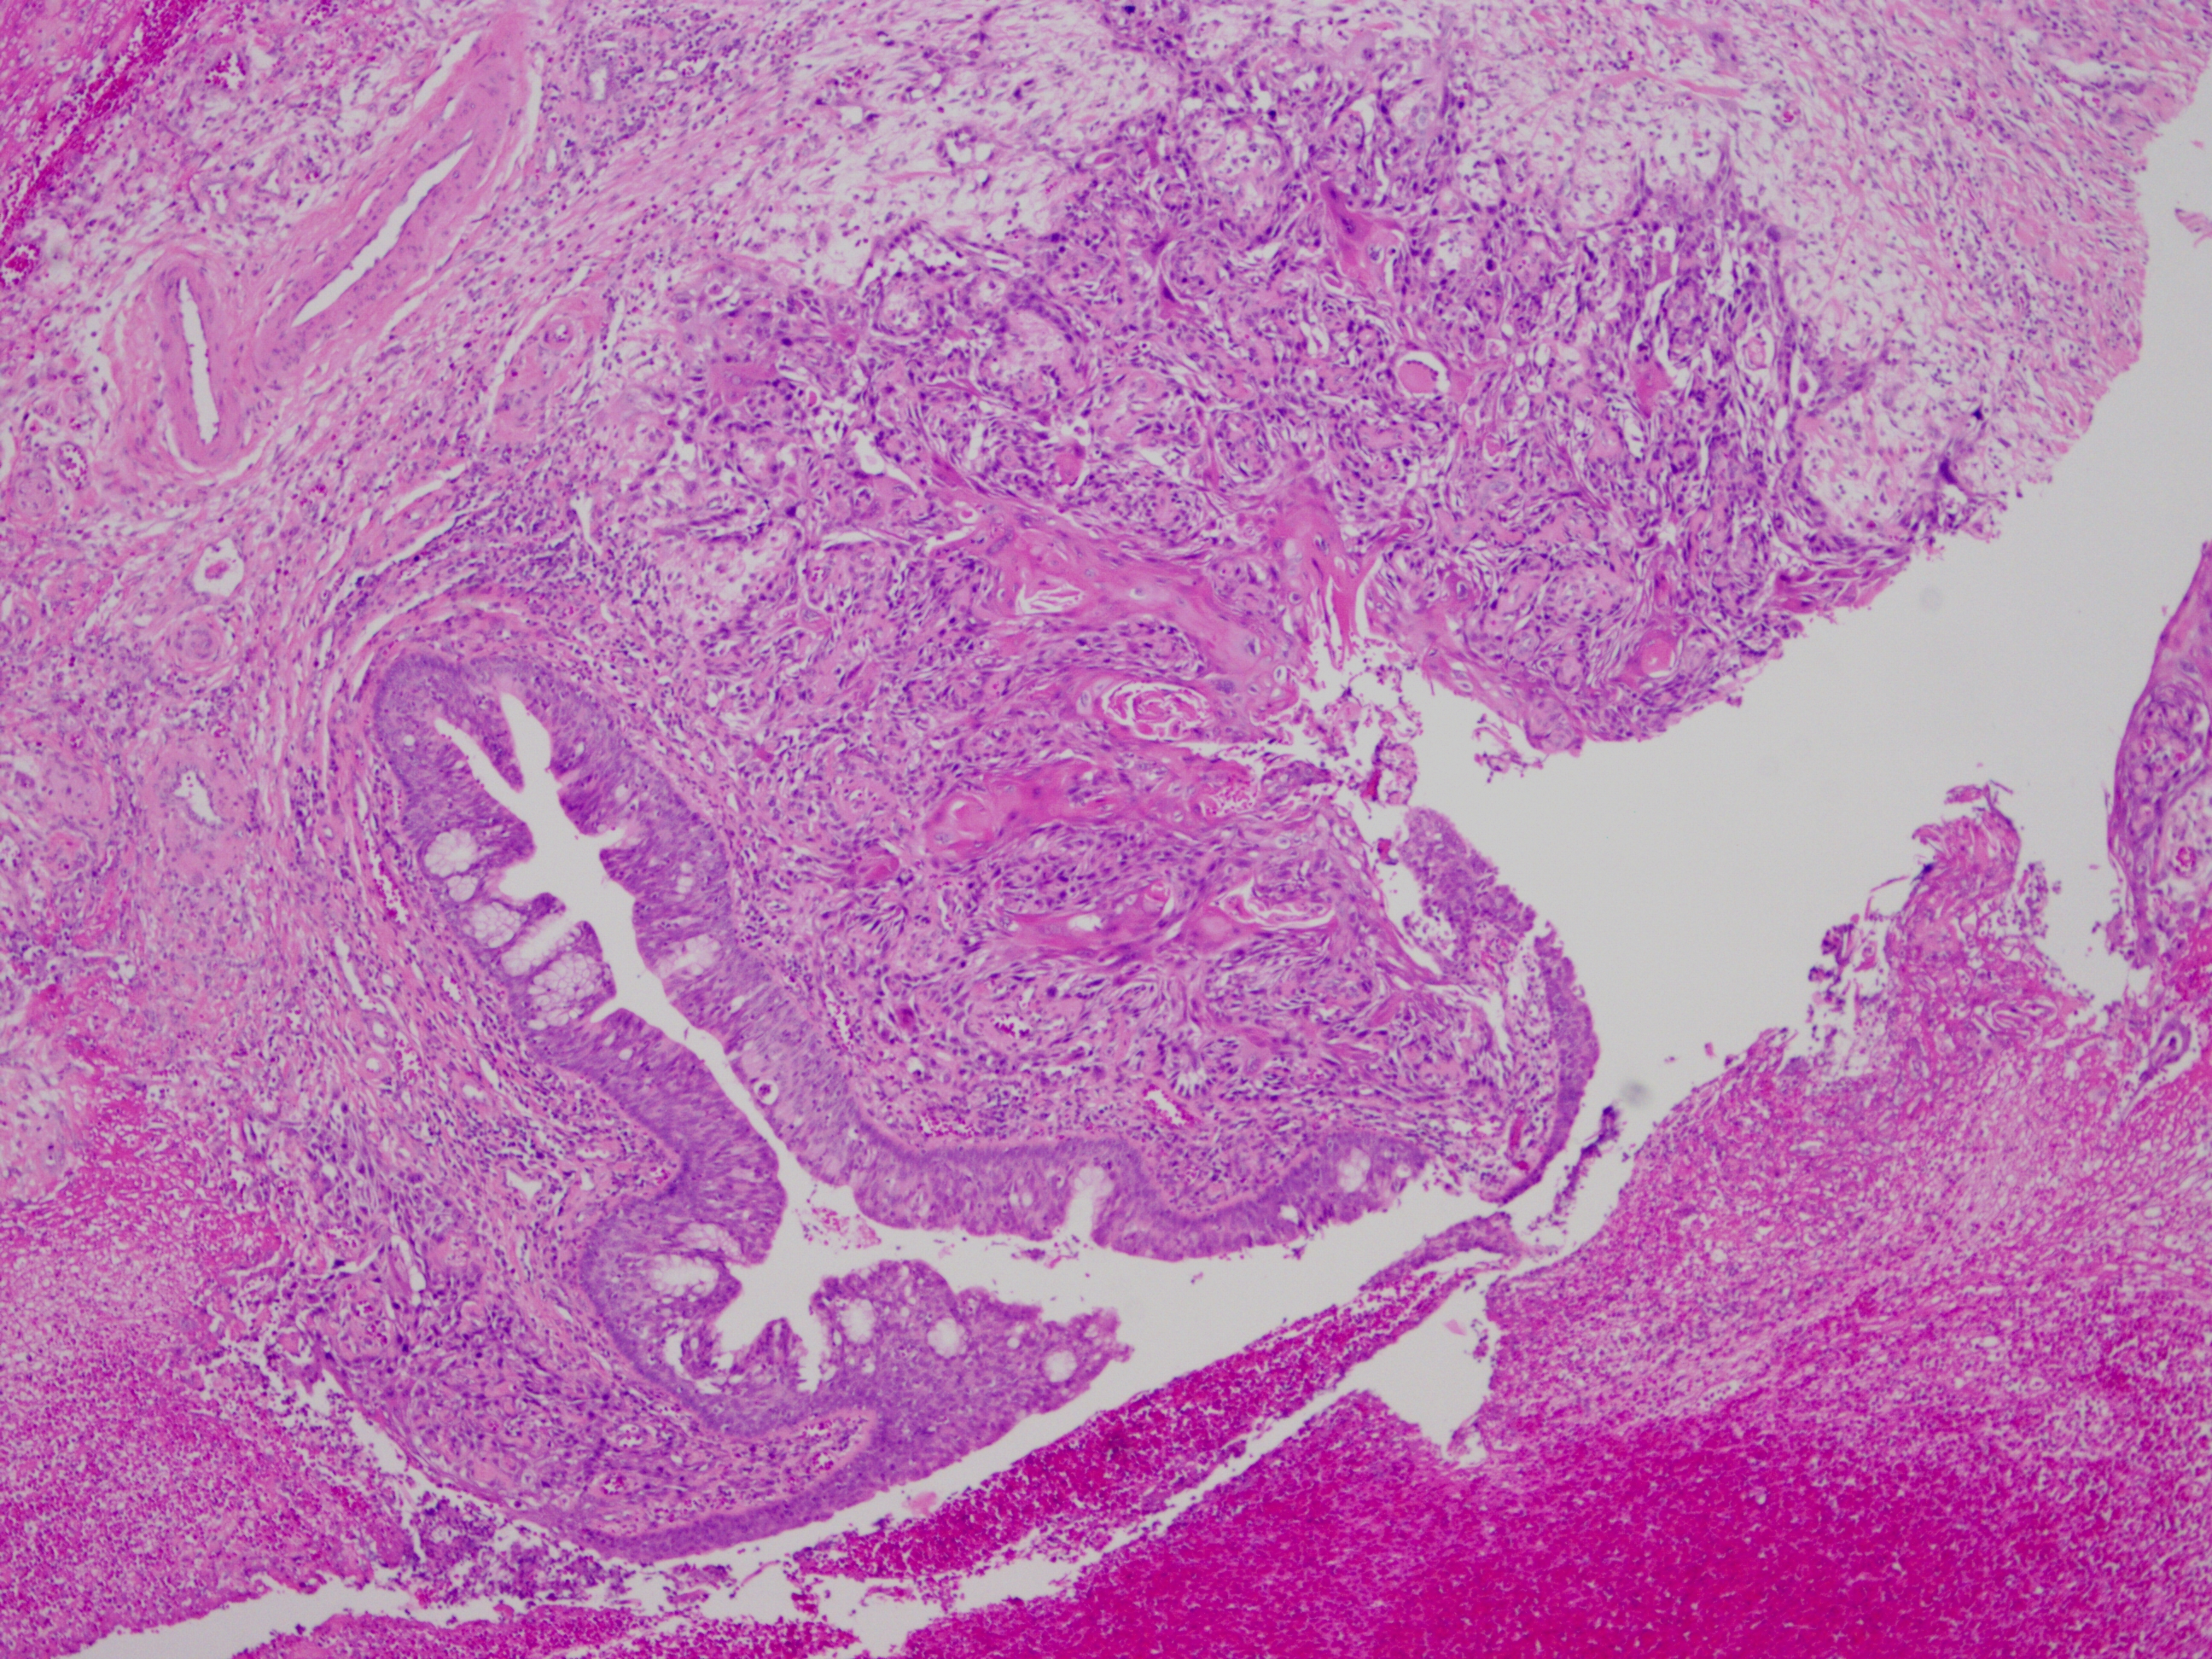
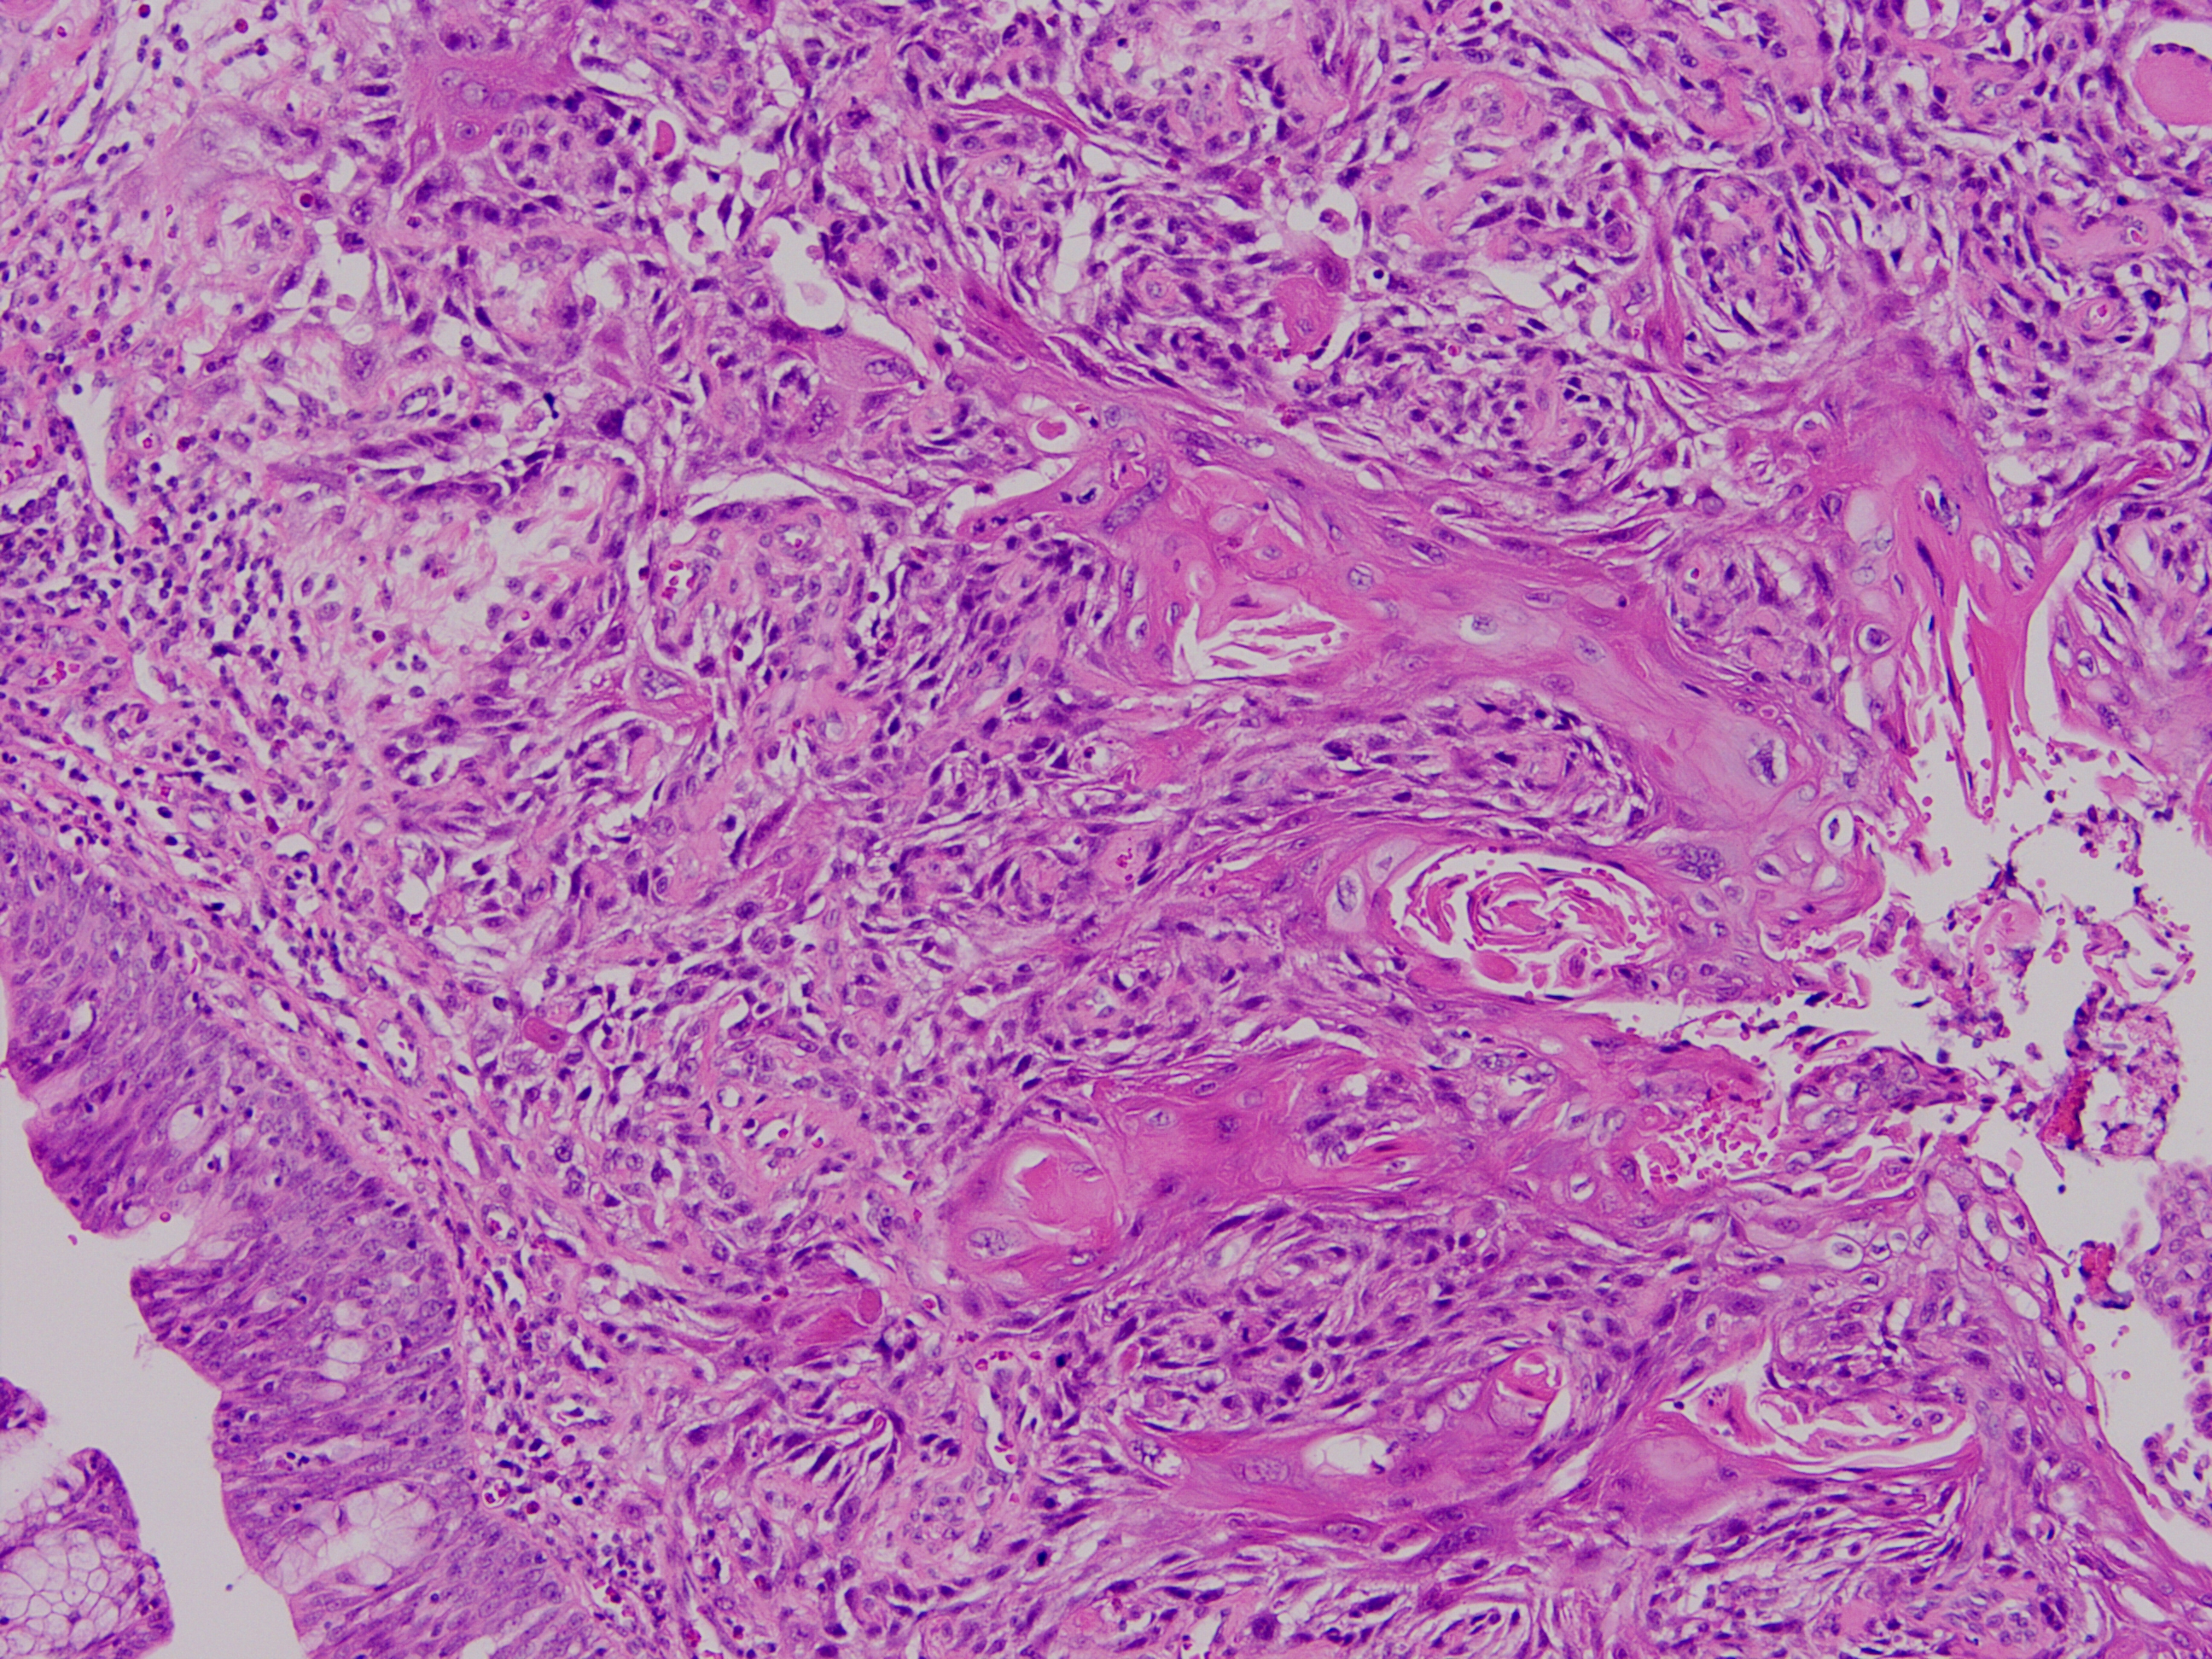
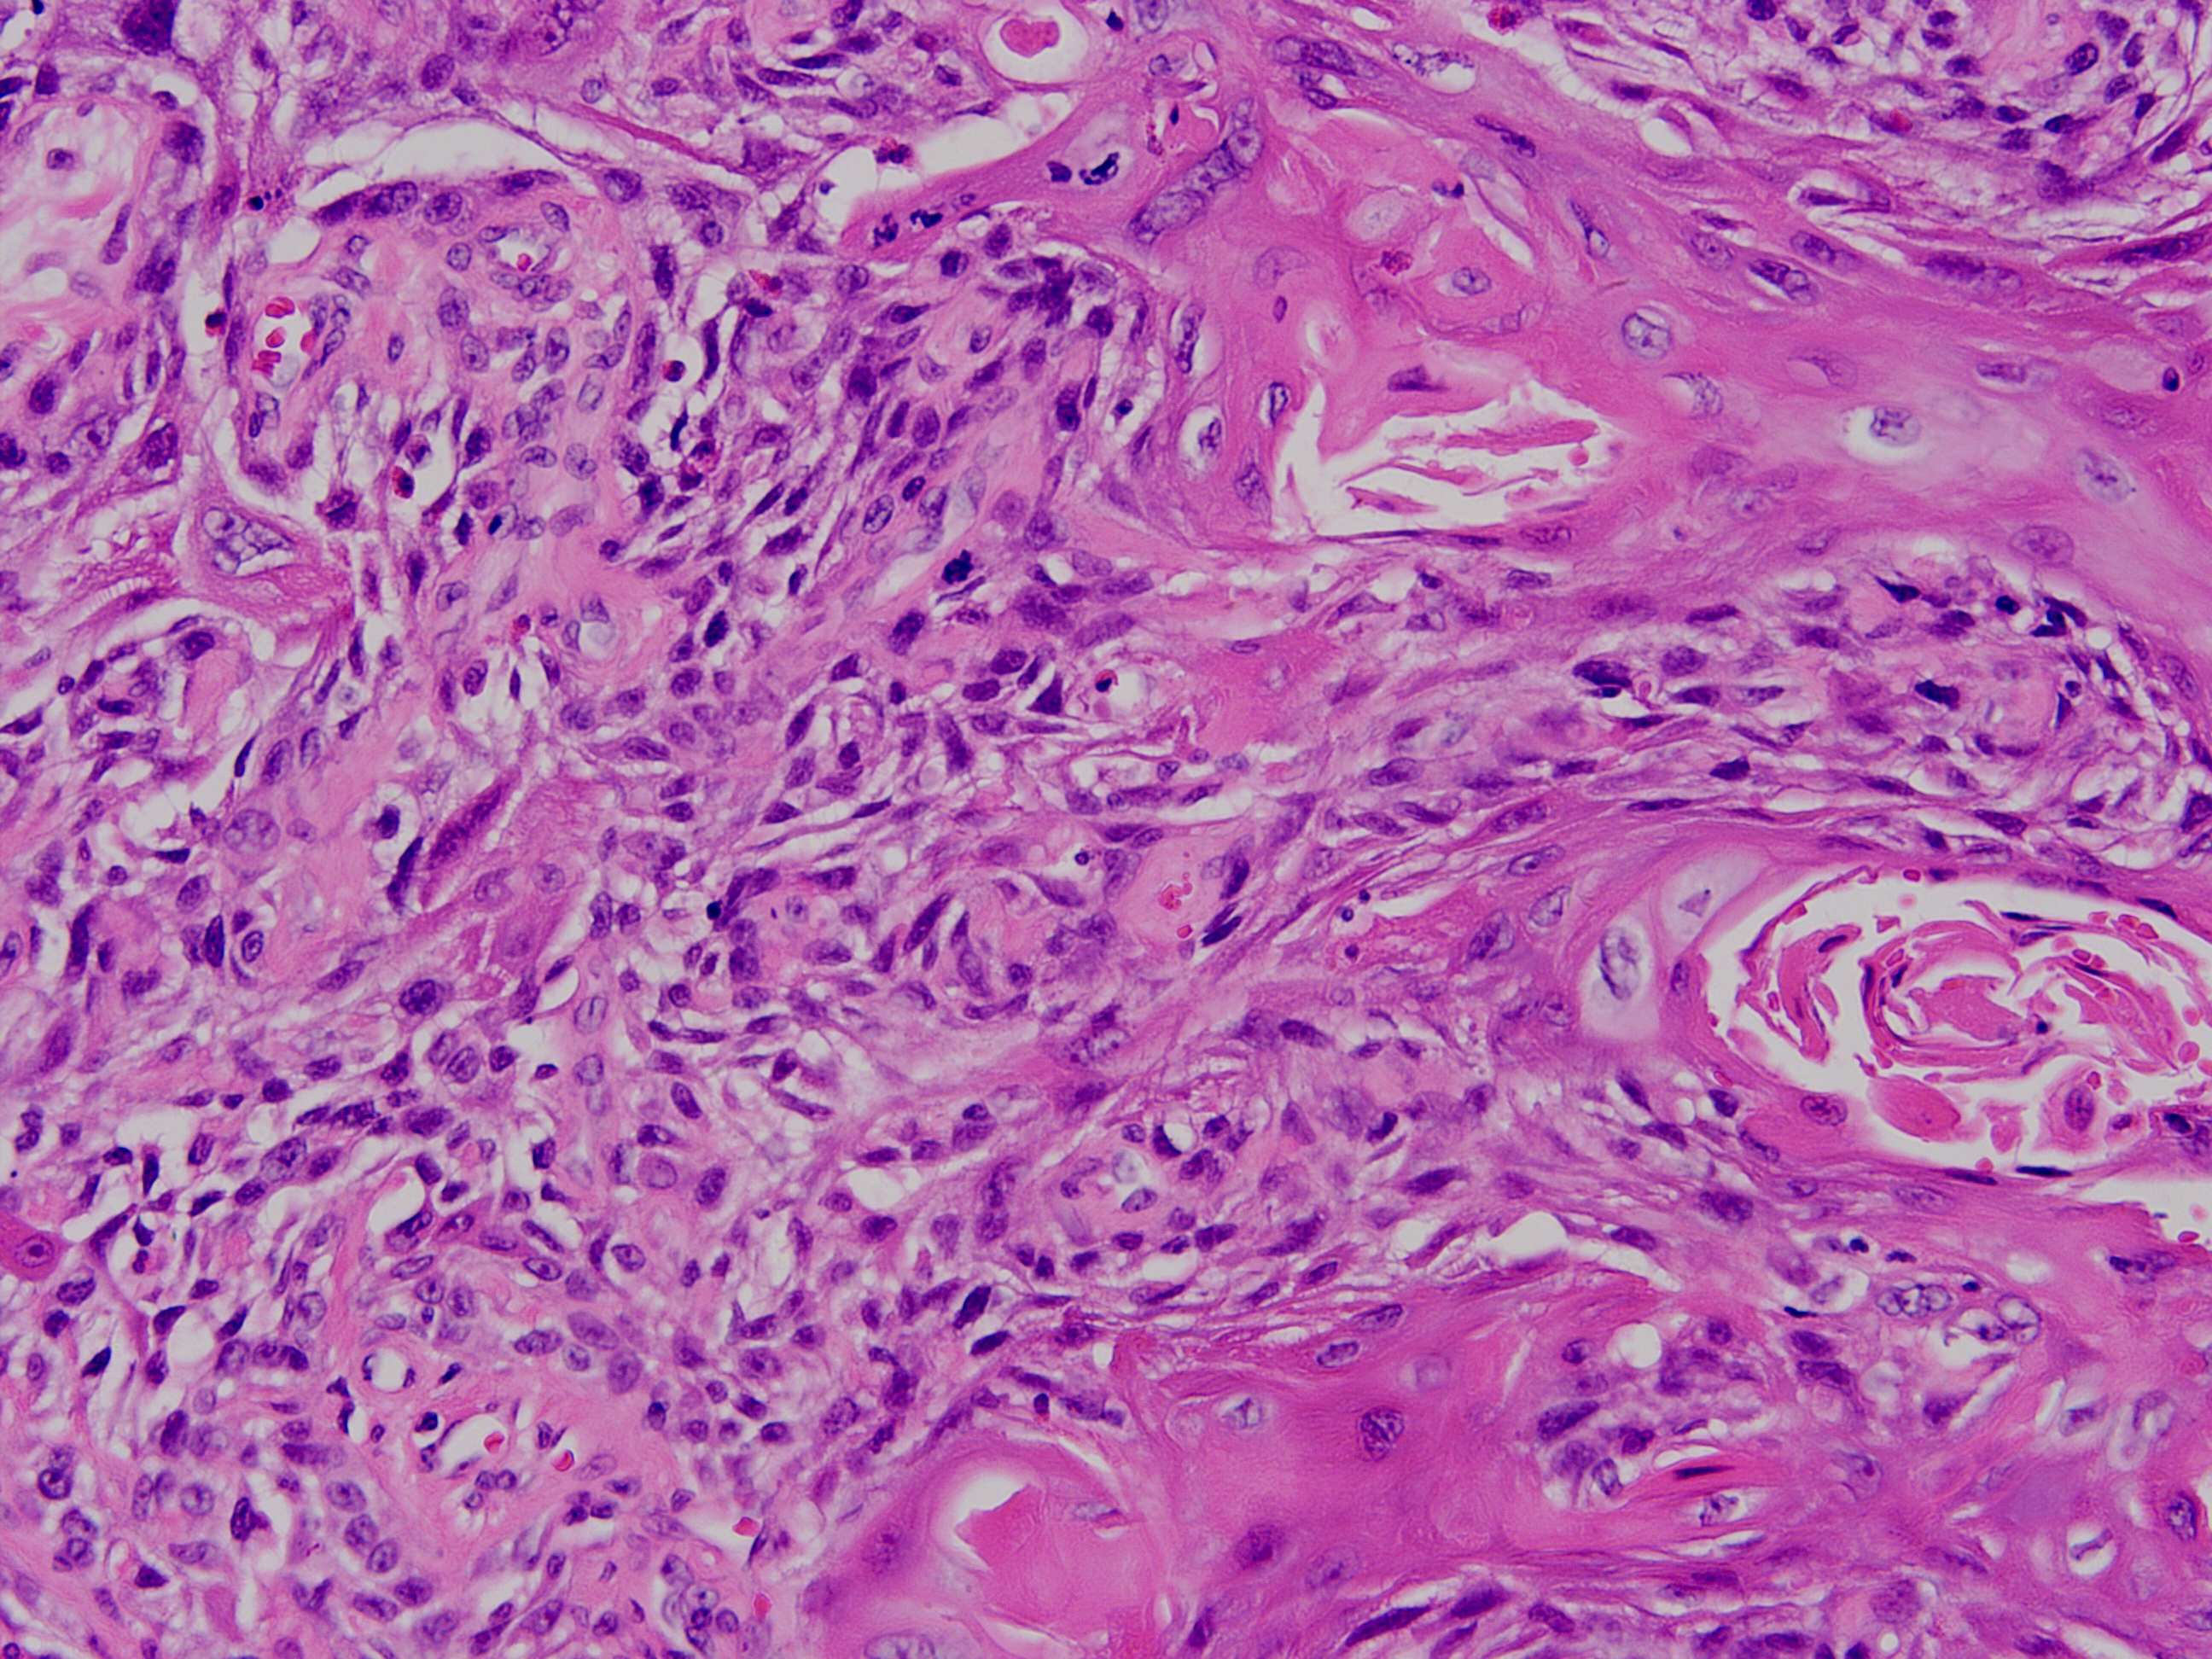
Paraffin section from the oral cavity or oropharynx, H&E: three microscope photos from the tumor using 4x, 10x and 20x objectives, in that order.
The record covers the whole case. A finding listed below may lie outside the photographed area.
{"diagnosis": "squamous cell carcinoma", "differentiation": "moderately differentiated", "recorded_in_chart": {"perineural_invasion": false, "vascular_invasion": false, "lymph_node_metastasis": false, "resection_margin": "clear of tumor"}}